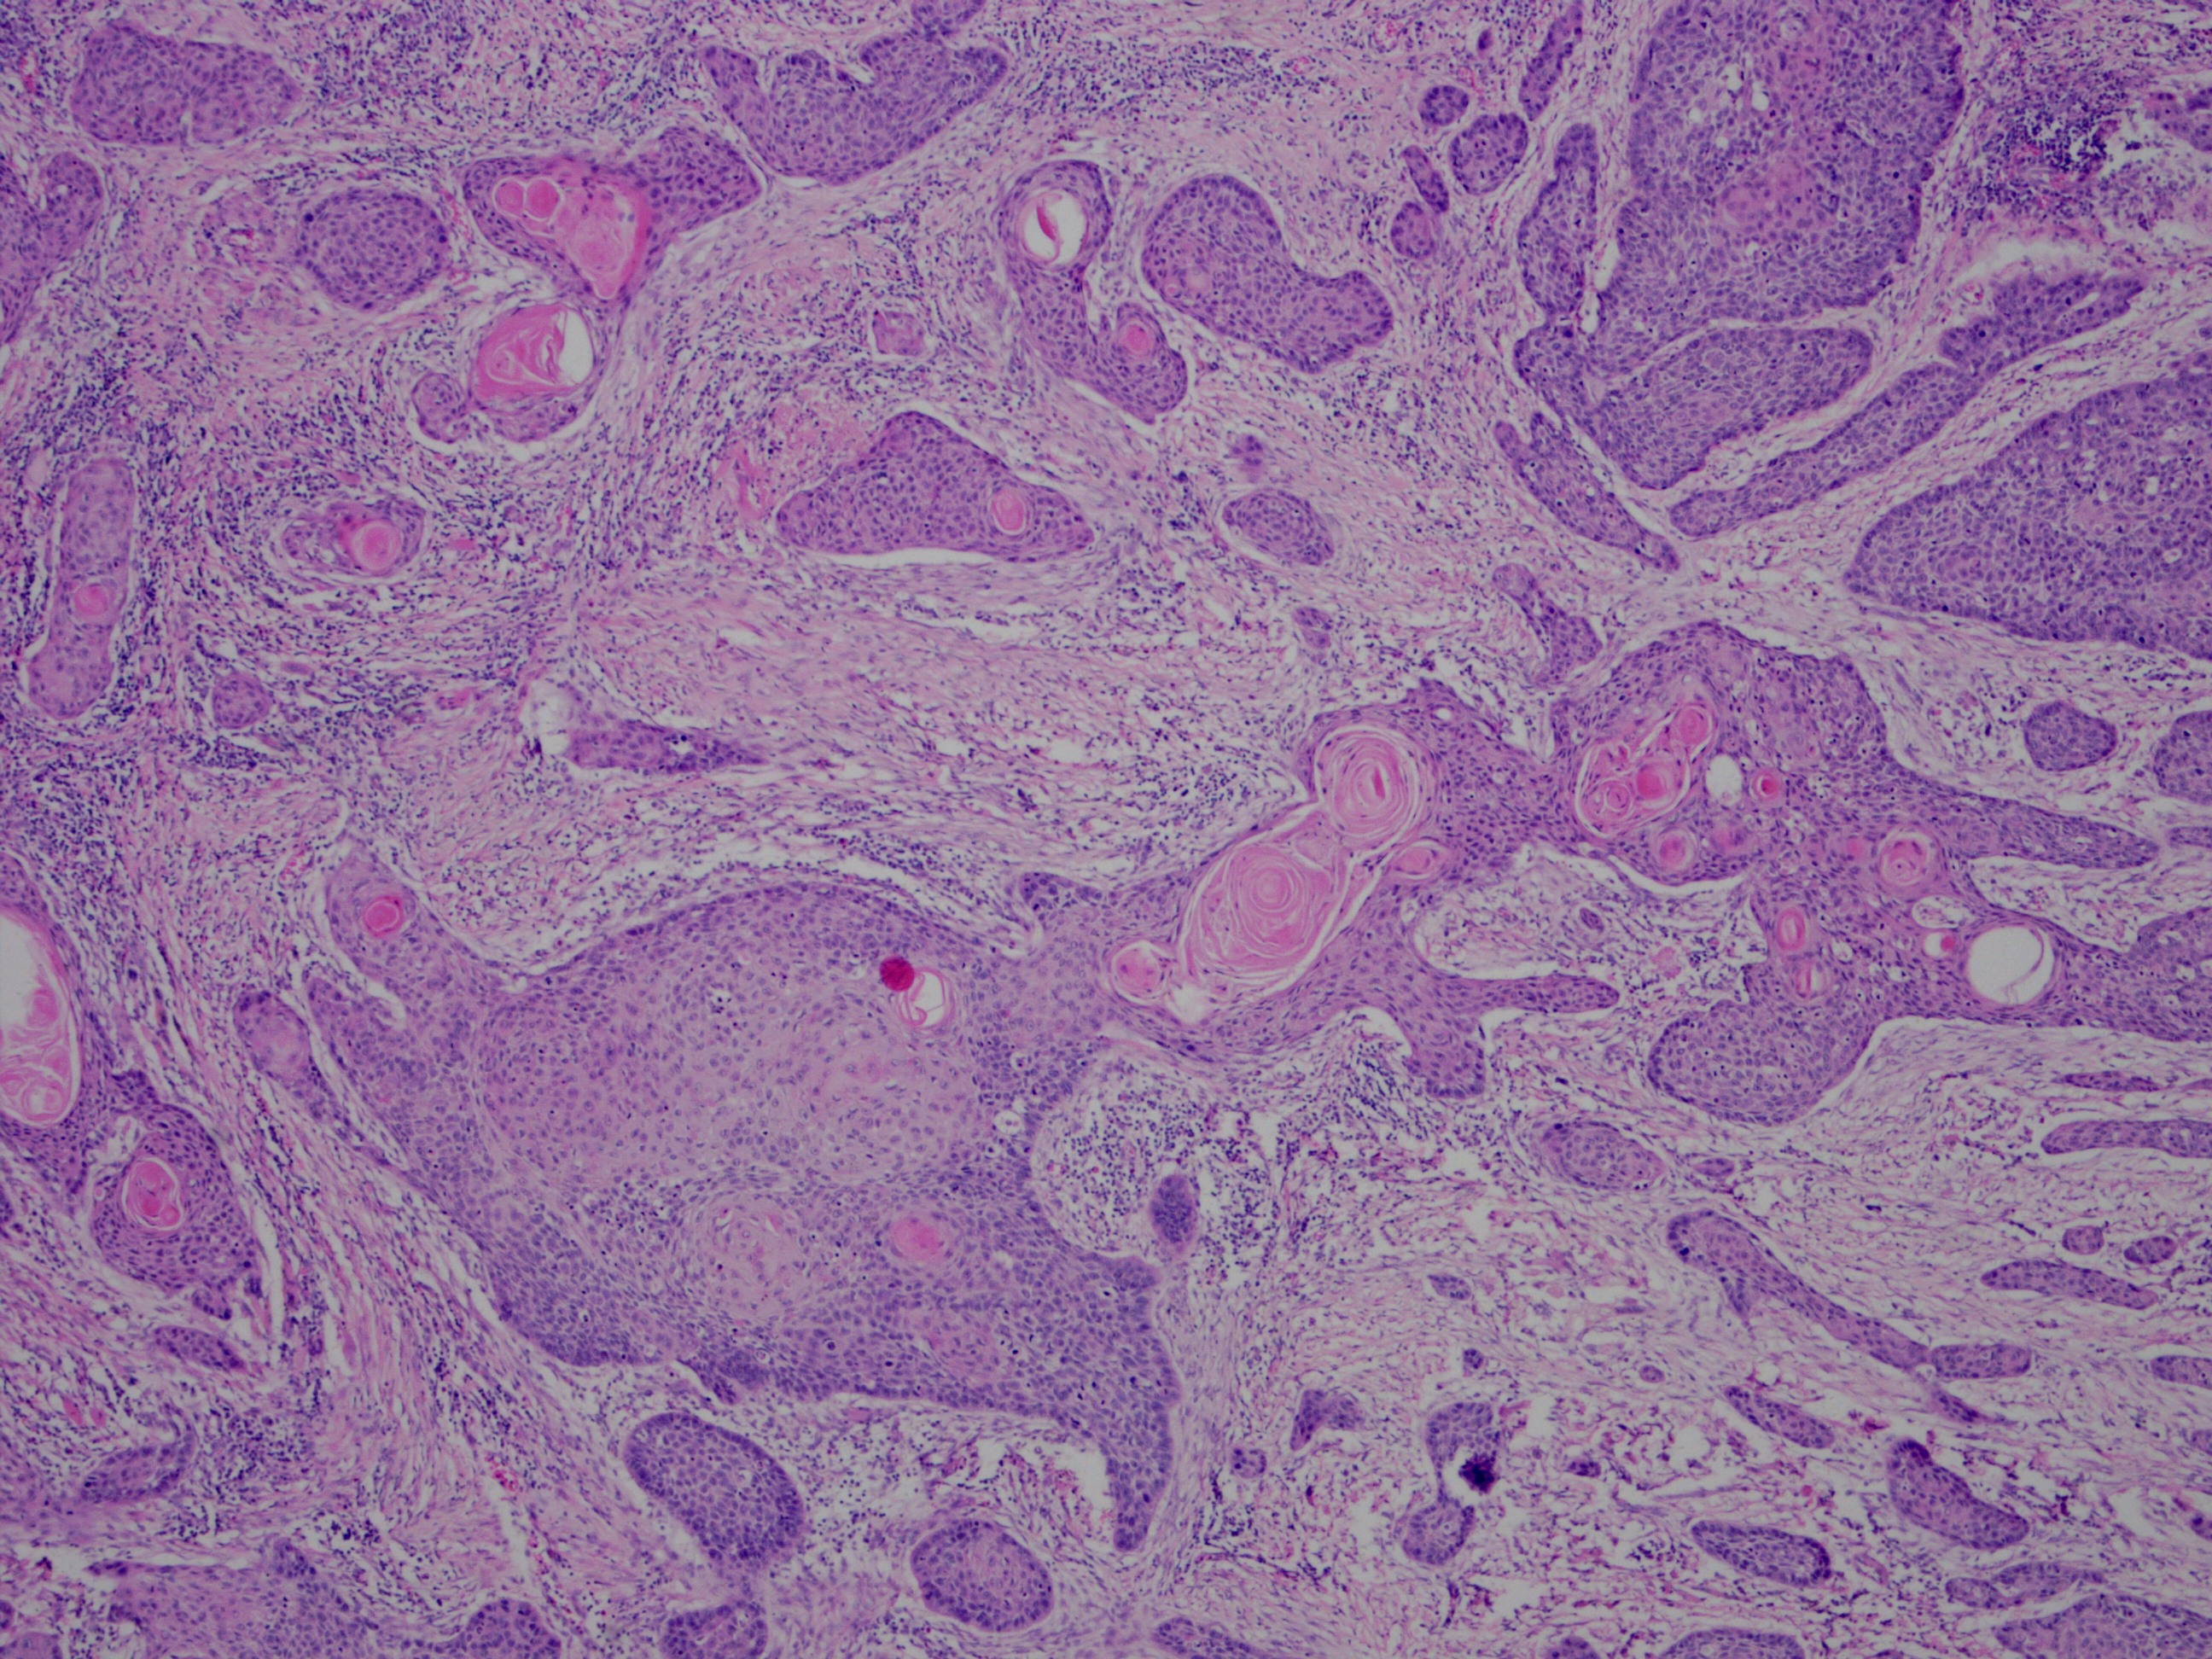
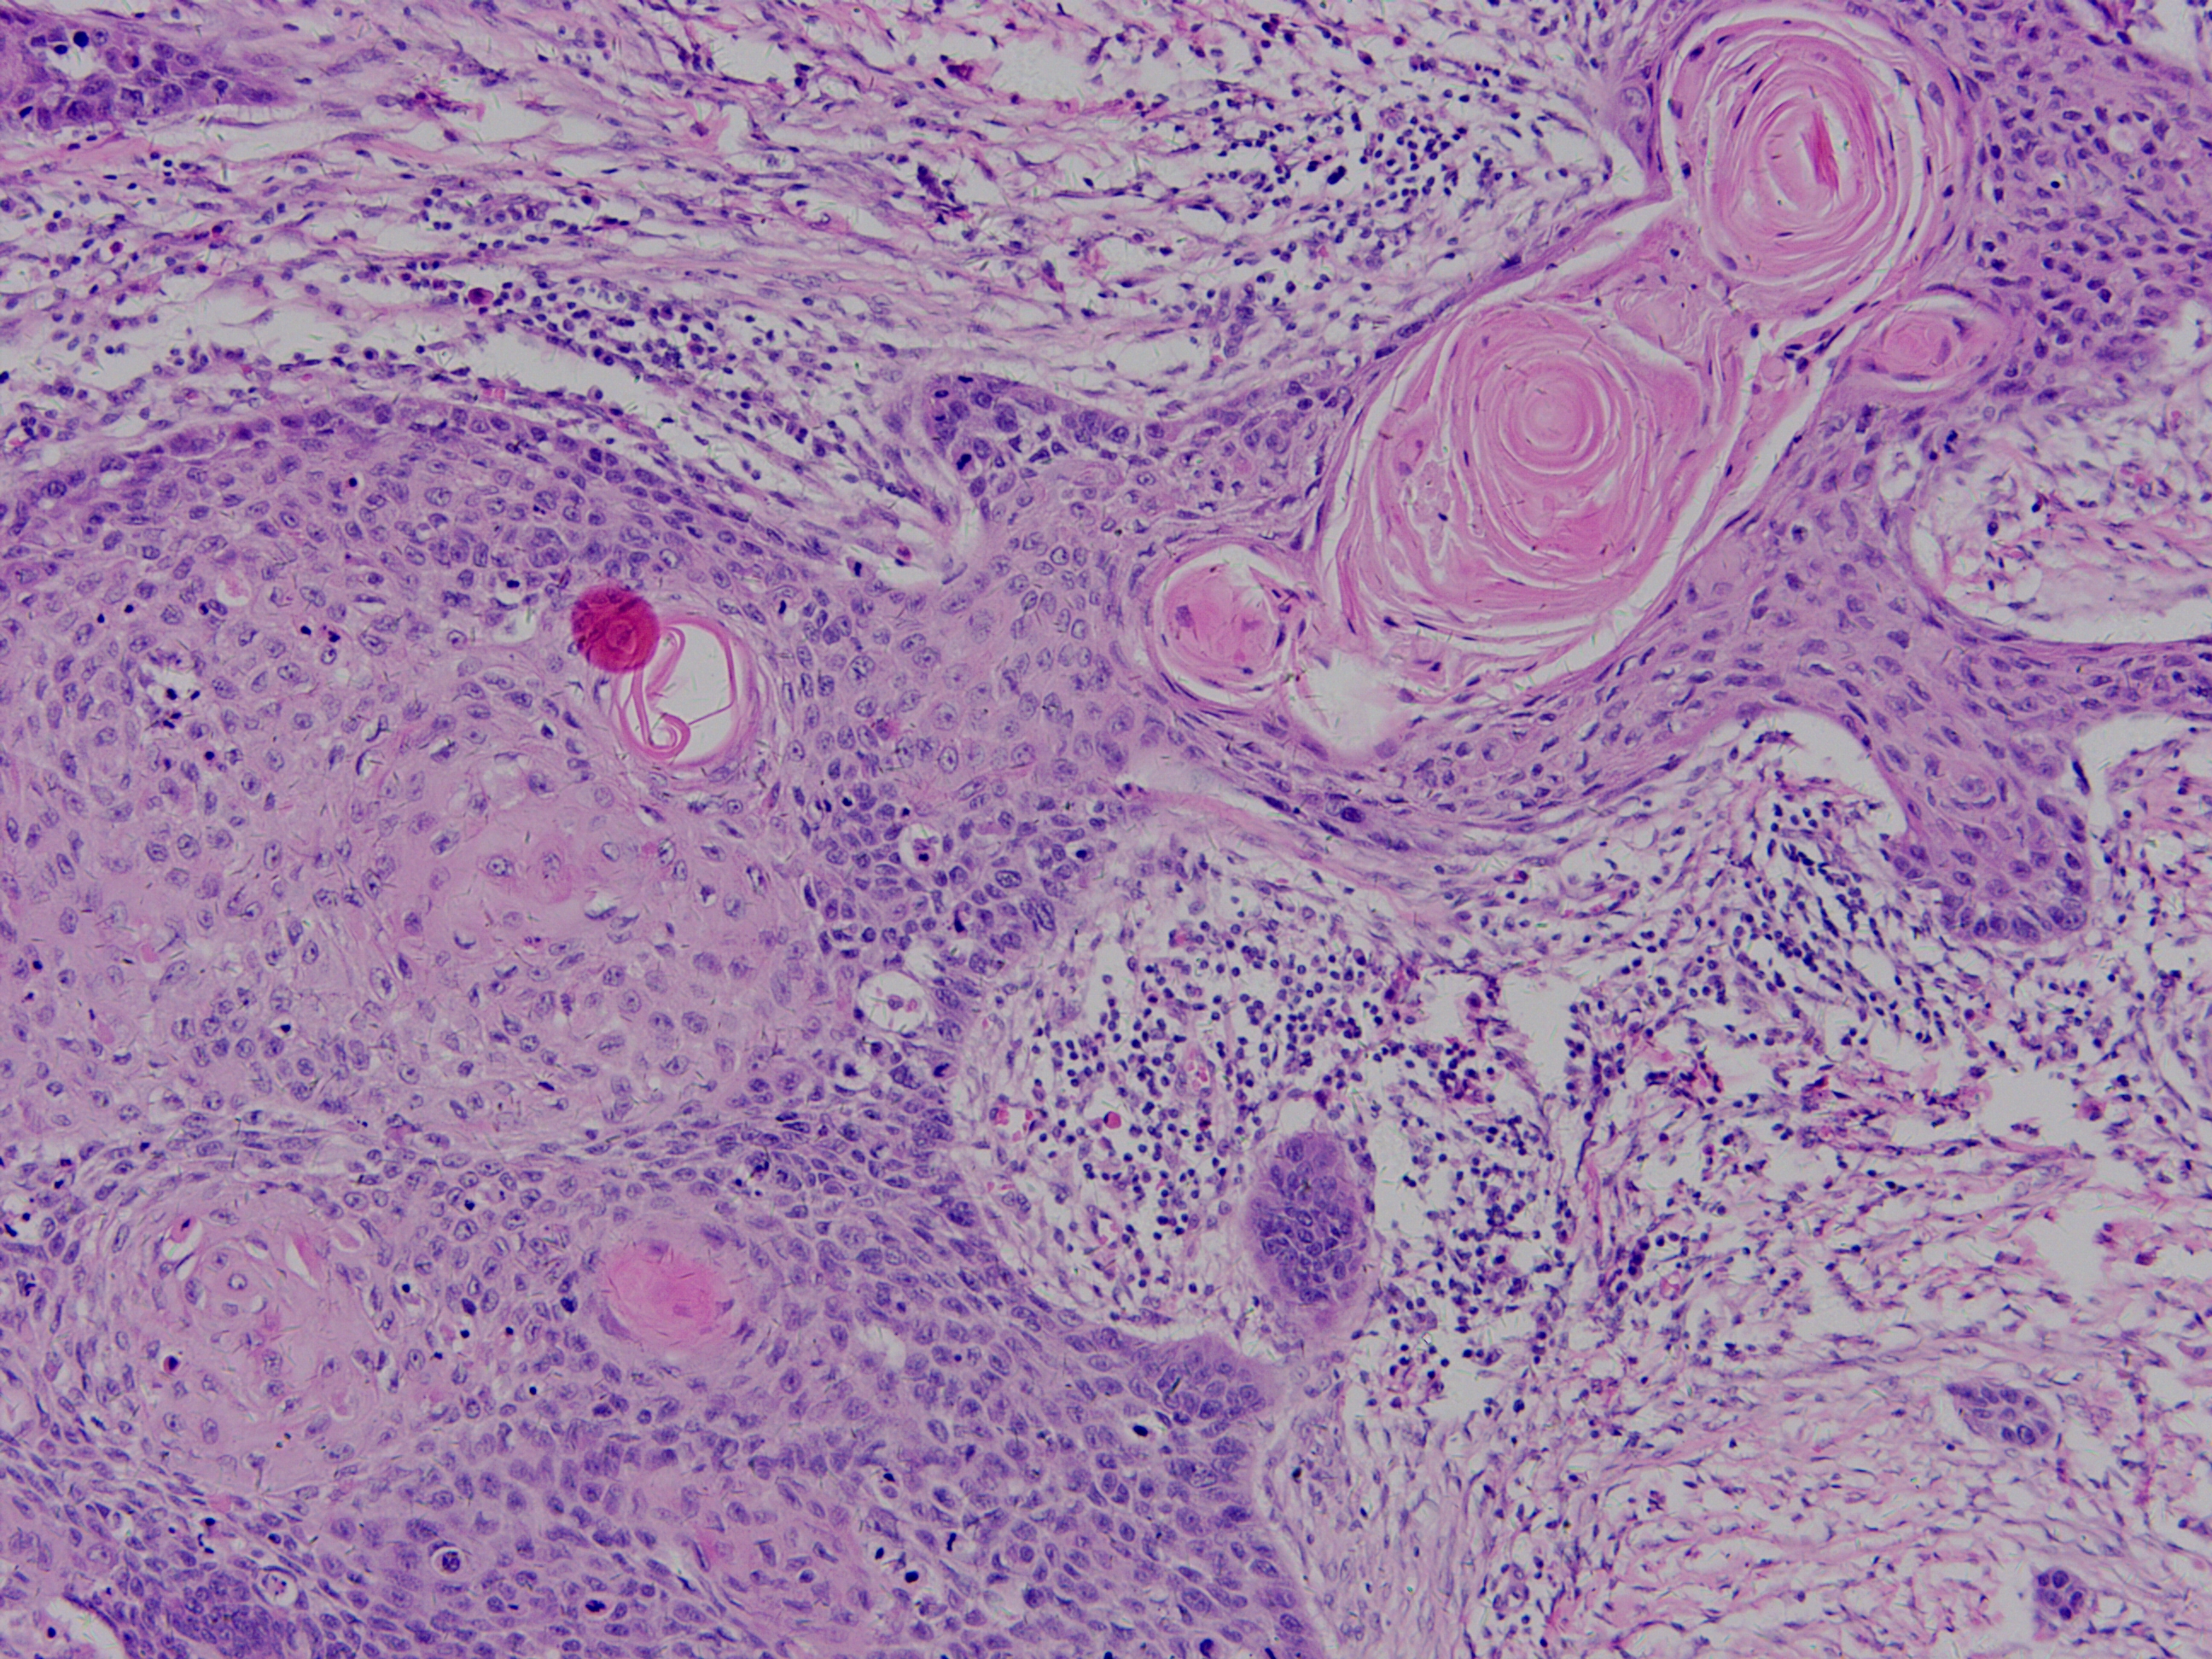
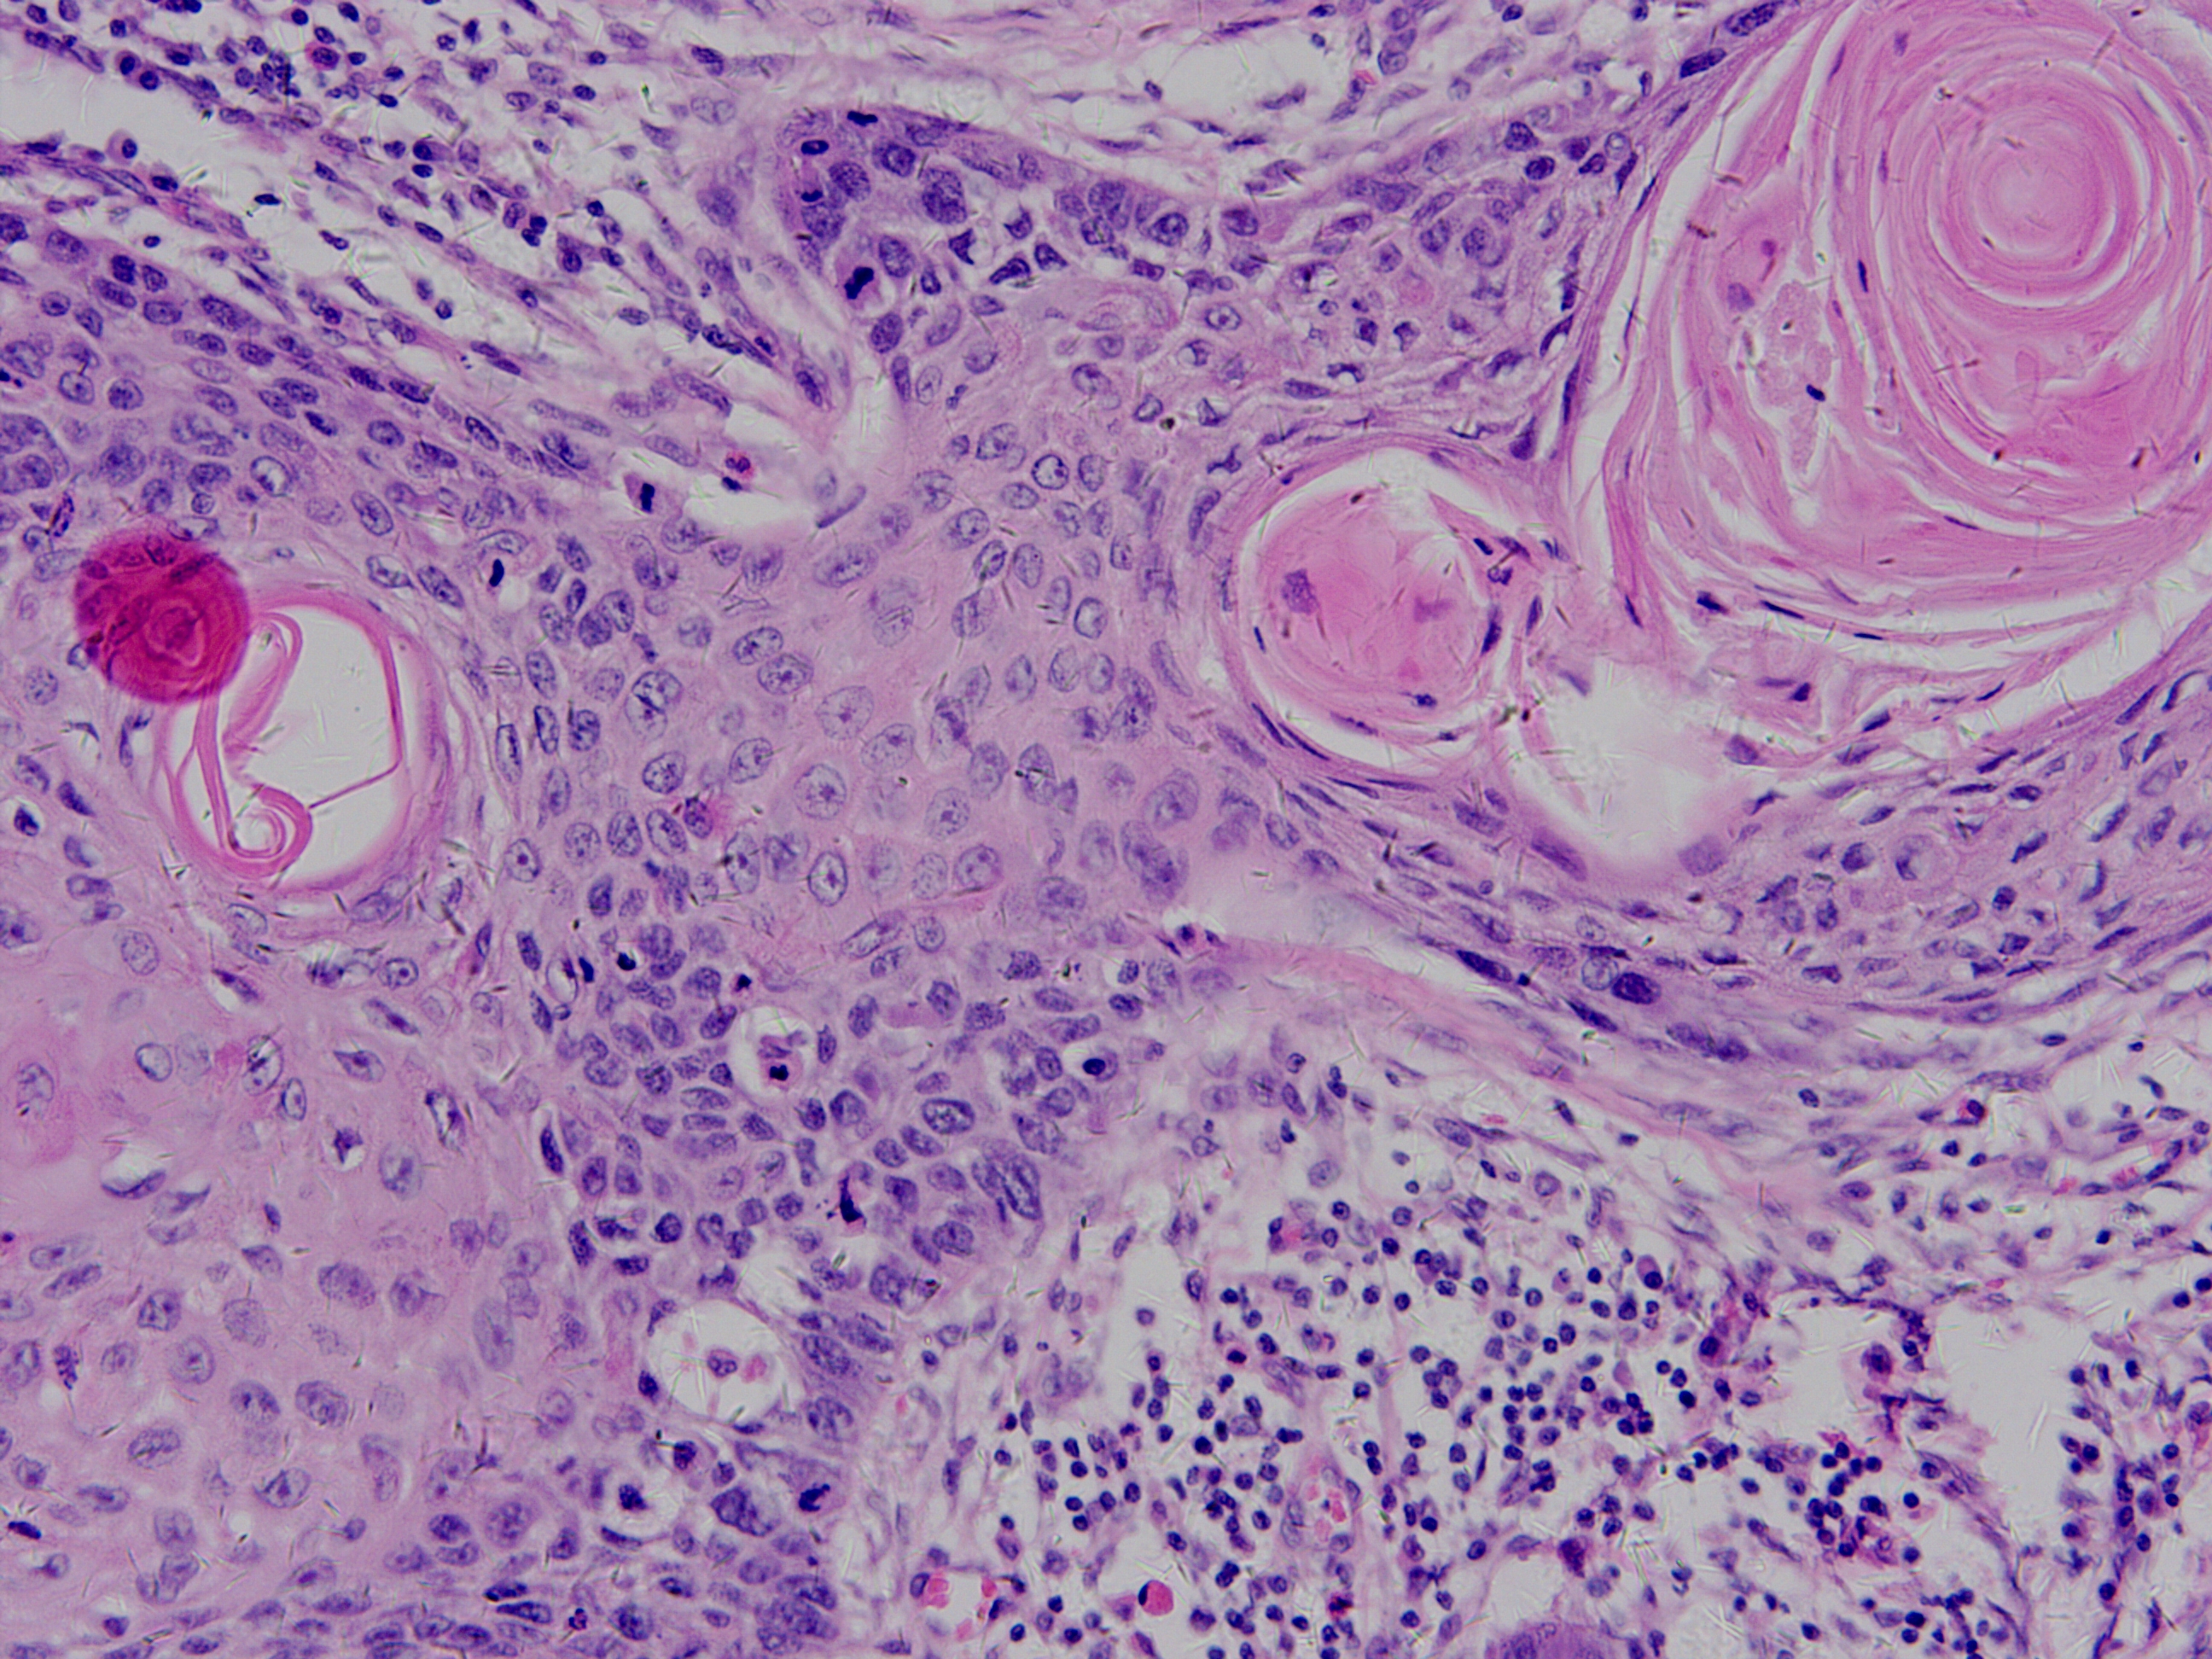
H&E section from the gingiva or jaw showing the tumor core using 4x, 10x and 20x objectives, in that order.
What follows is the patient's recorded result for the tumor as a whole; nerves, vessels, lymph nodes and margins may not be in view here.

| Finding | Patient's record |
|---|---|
| Diagnosis | squamous cell carcinoma |
| Differentiation | moderately differentiated |
| Vascular invasion | none recorded |
| Perineural invasion | none recorded |
| Regional lymph node metastasis | none recorded |
| Surgical margin | negative |